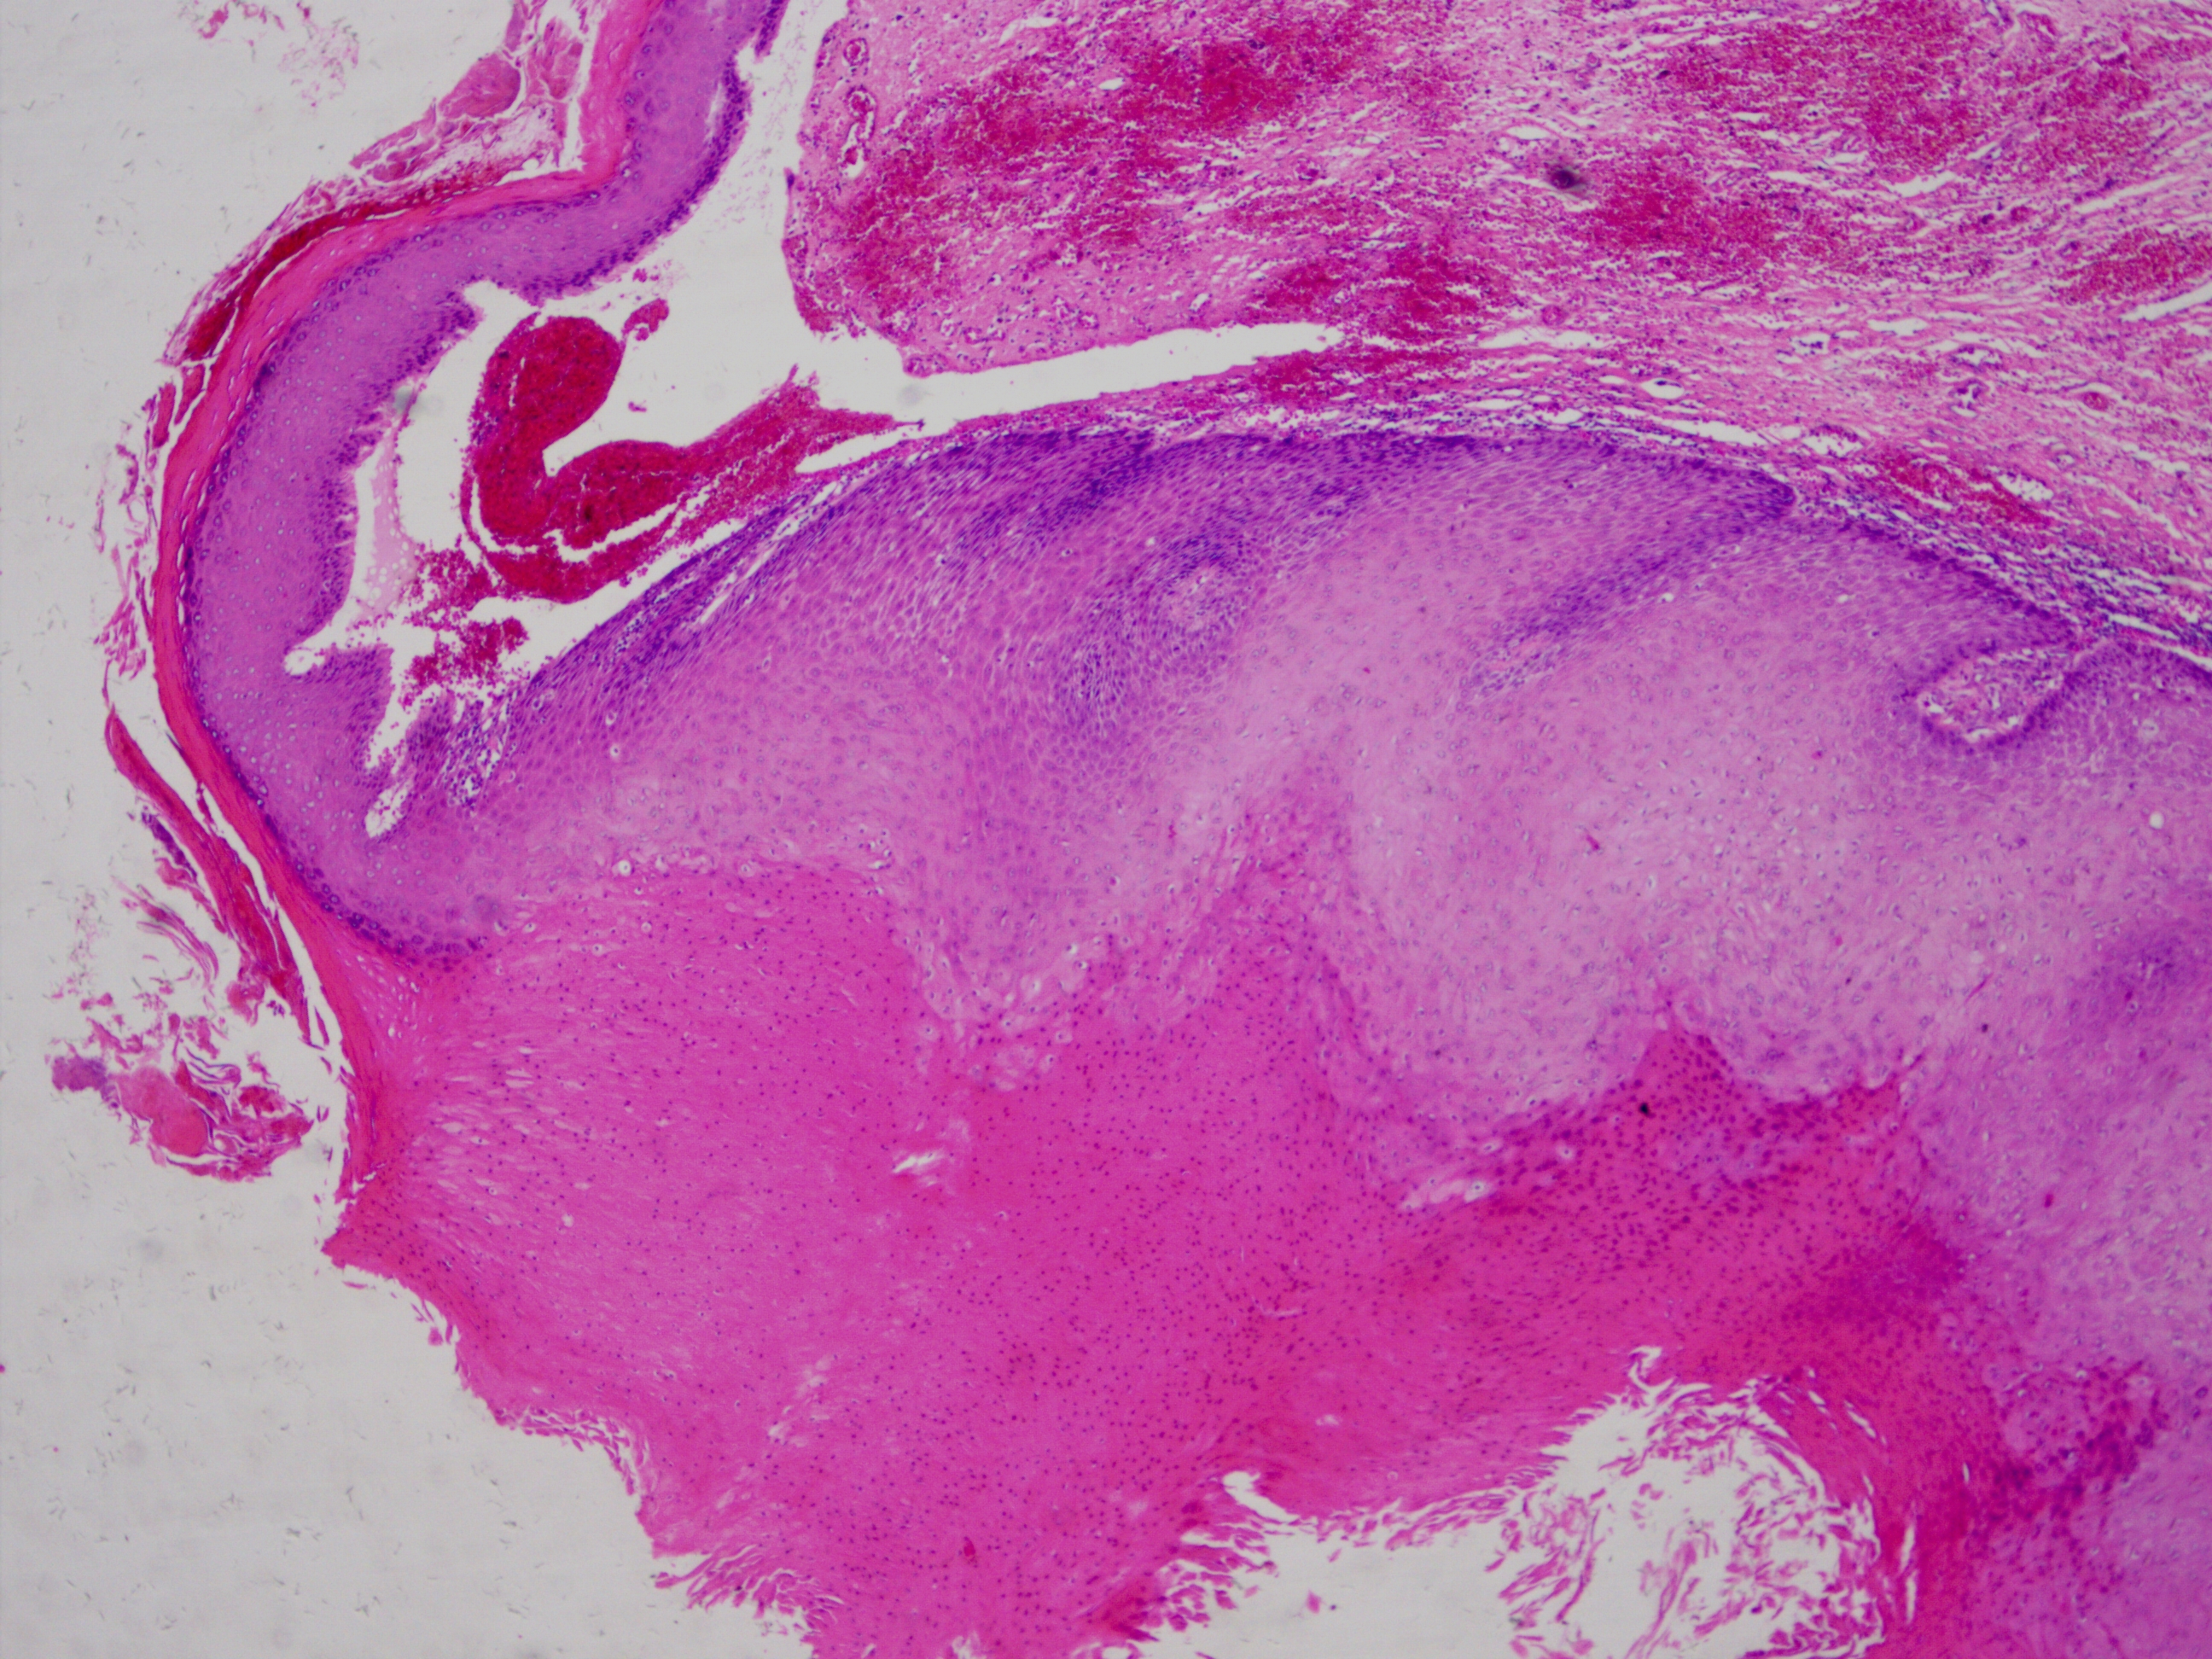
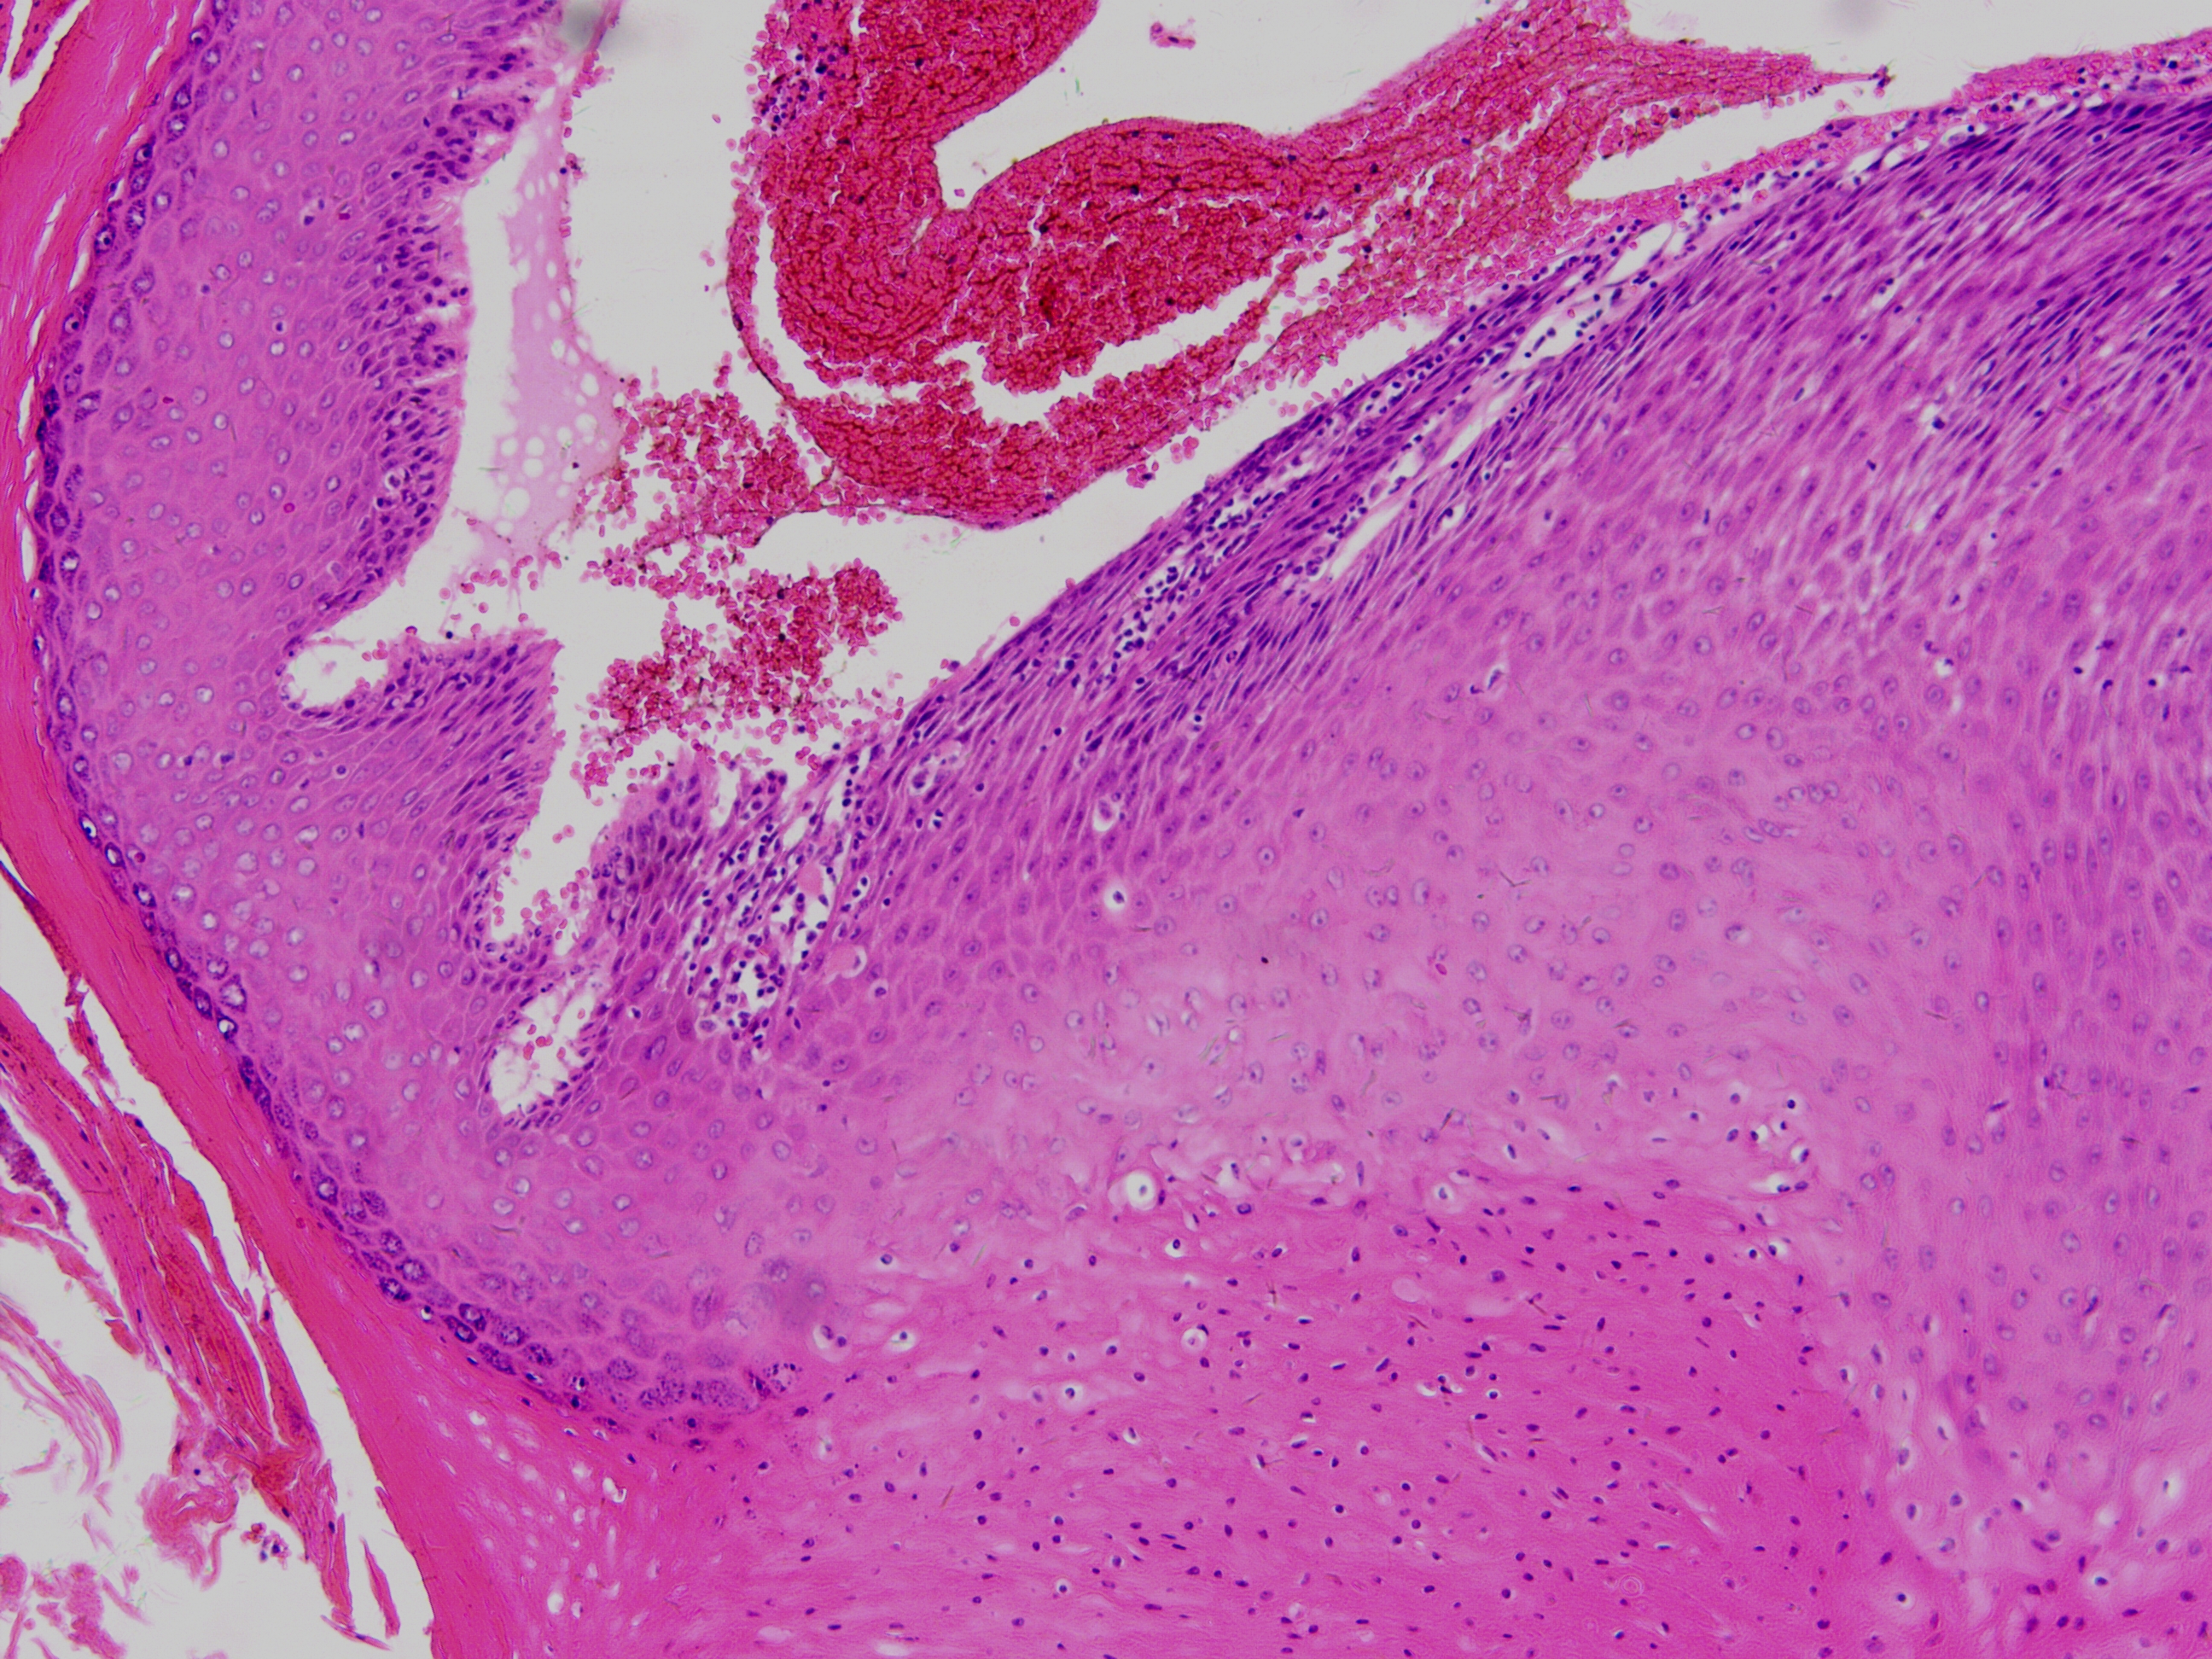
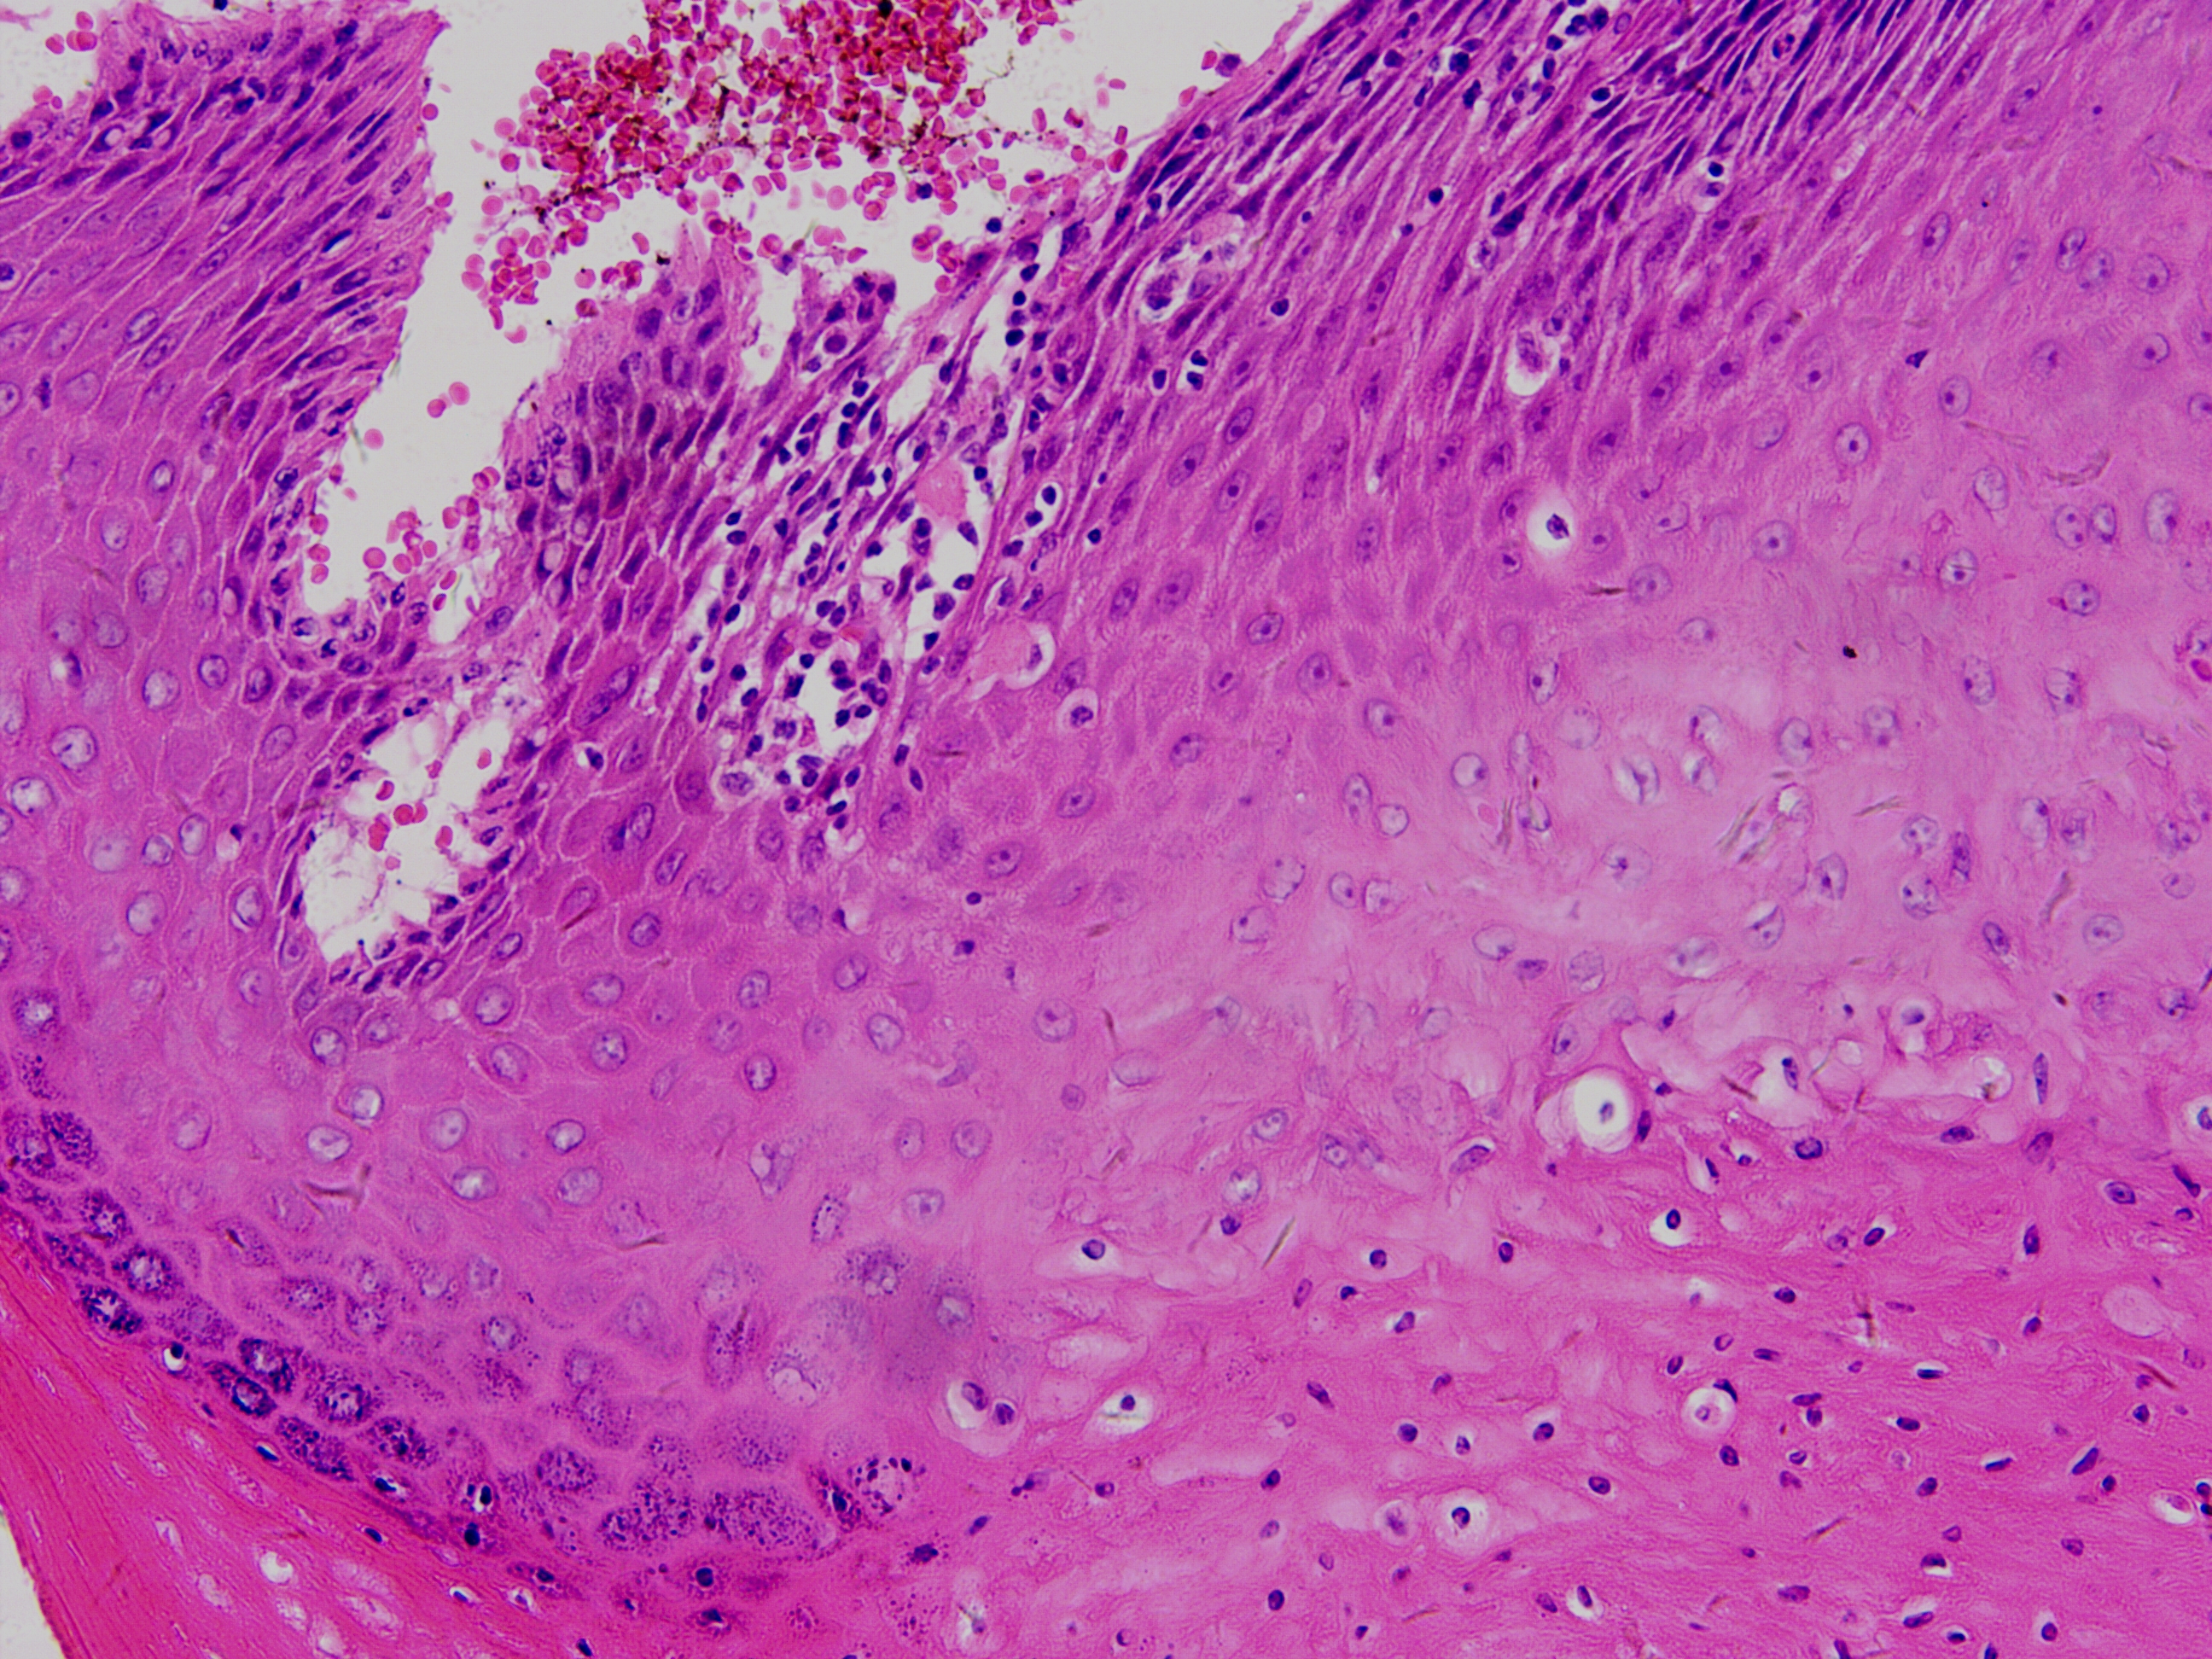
H&E section from the buccal mucosa showing the tumor at total magnifications of 40×, 100× and 200×, in that order.
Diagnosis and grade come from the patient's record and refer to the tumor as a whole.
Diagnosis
Squamous cell carcinoma (SCC), well differentiated.